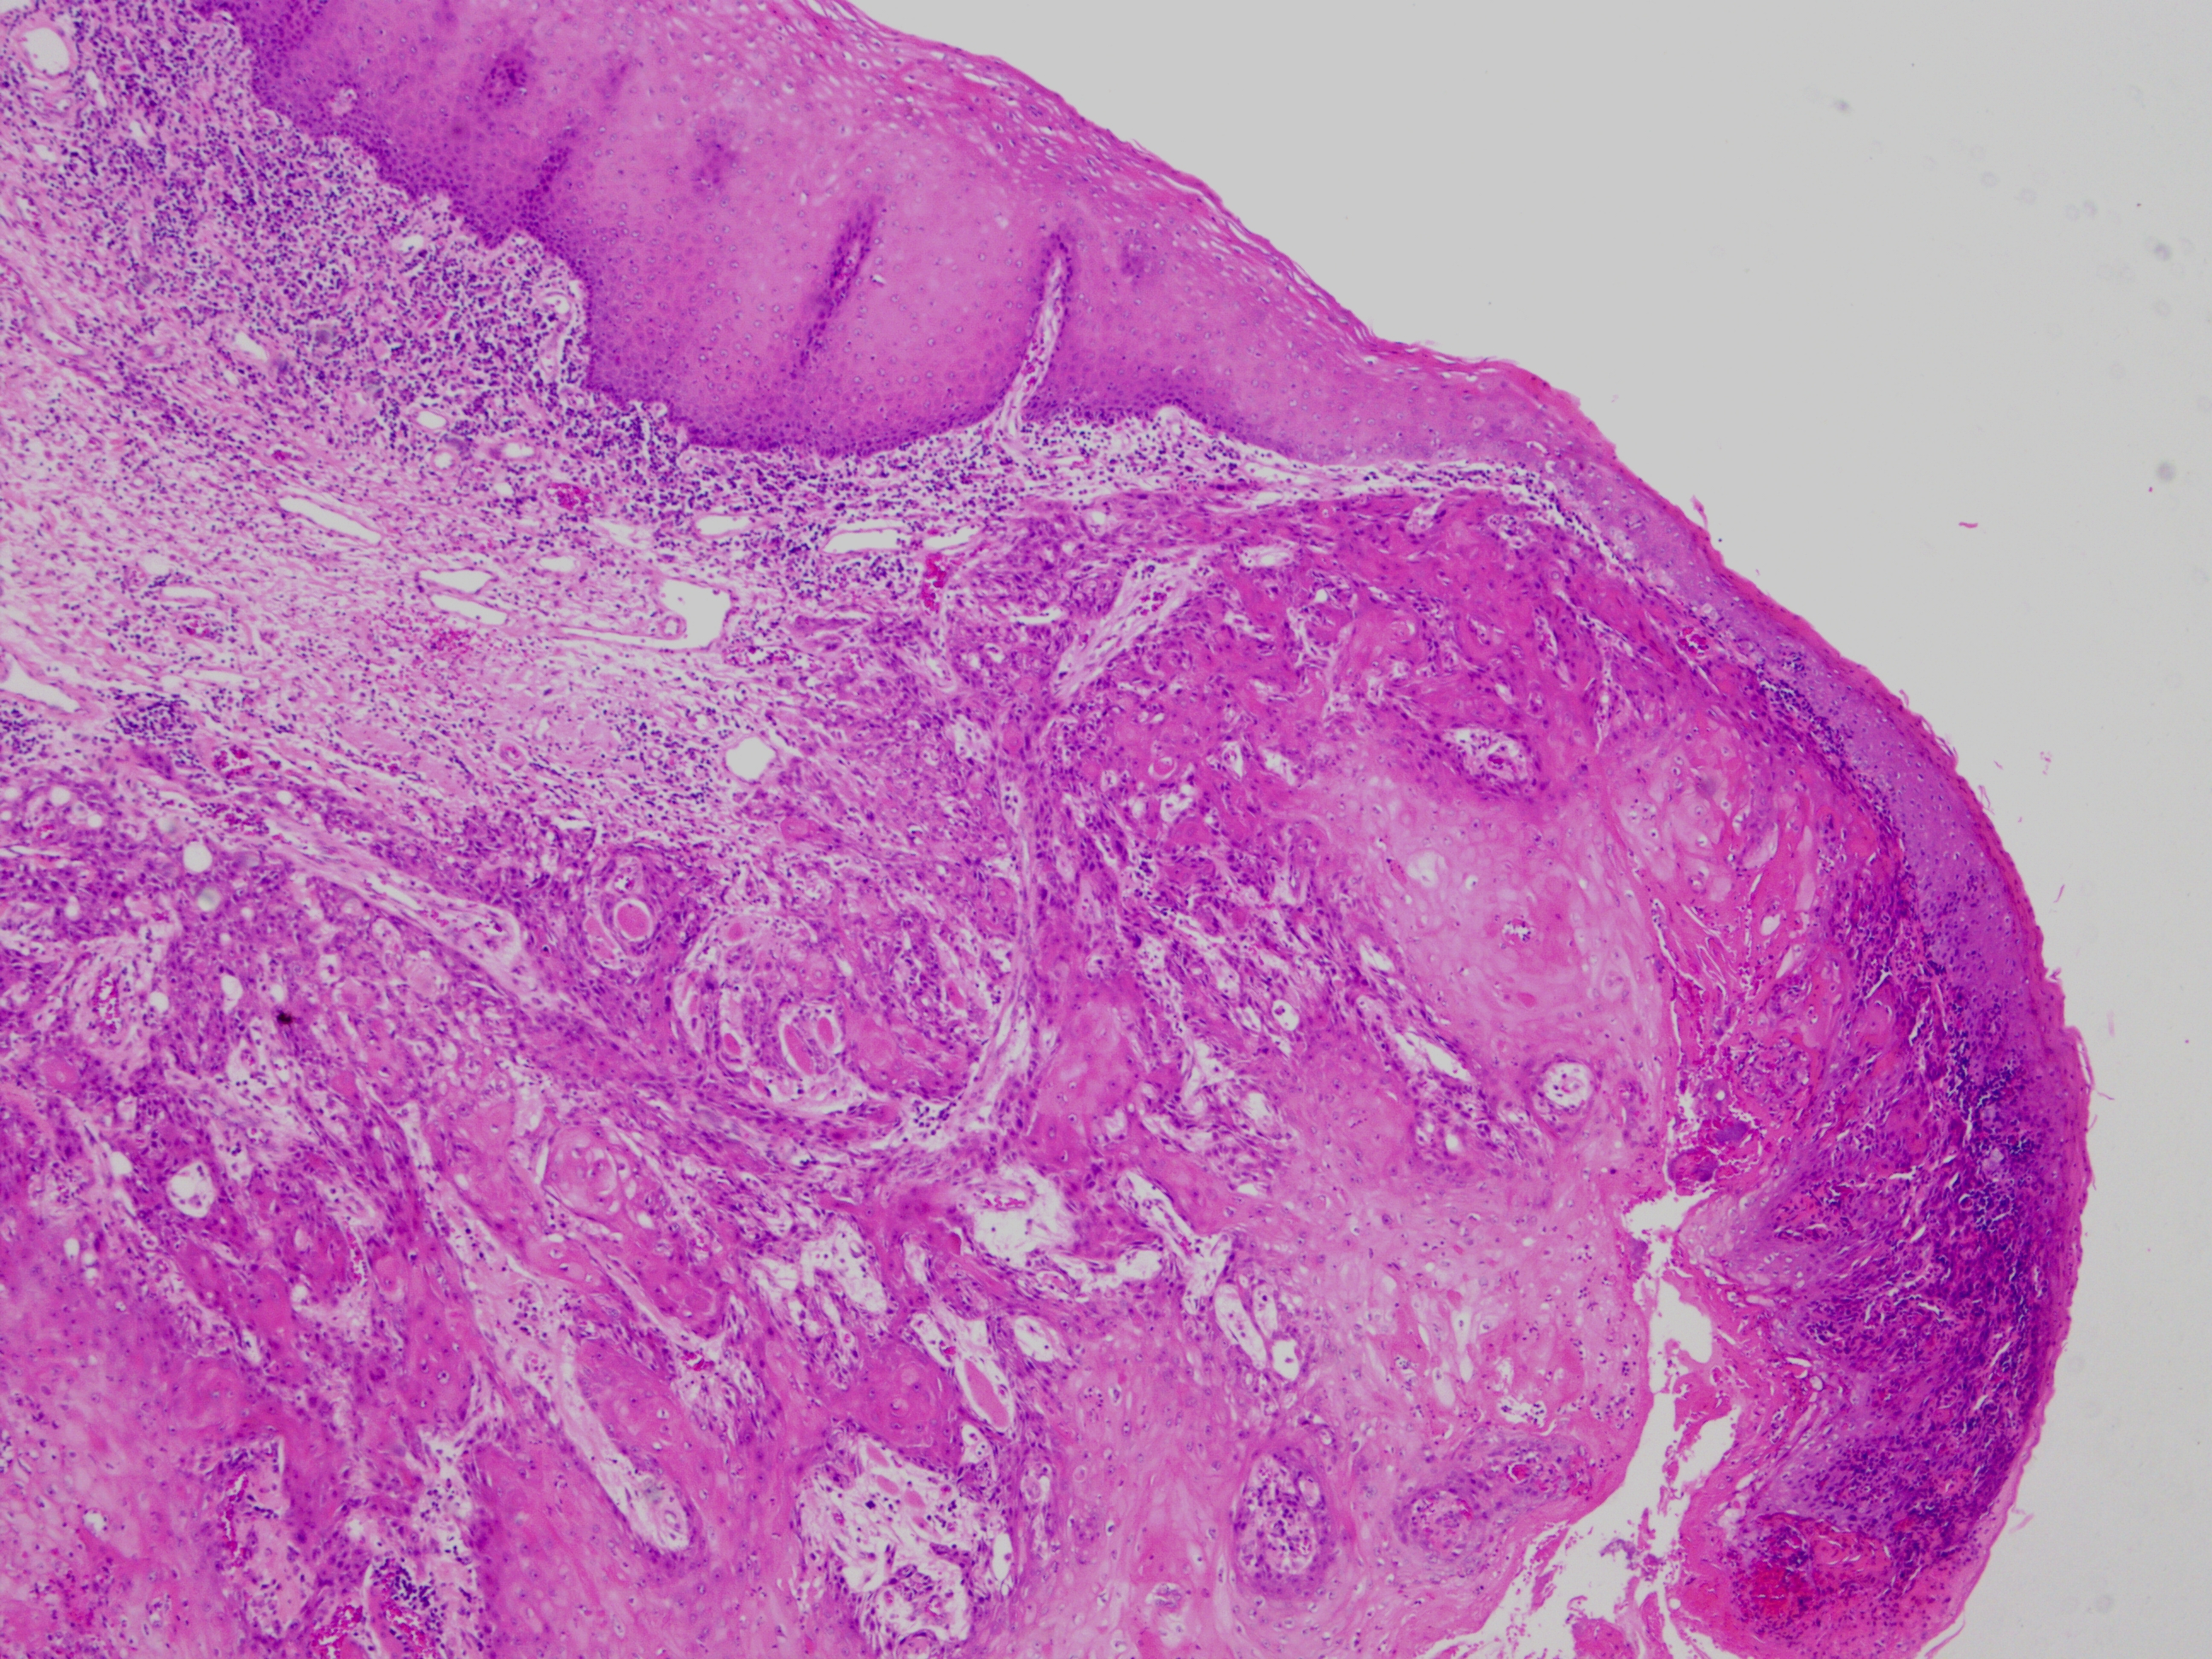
Image 1: H&E stain, original magnification ×40.
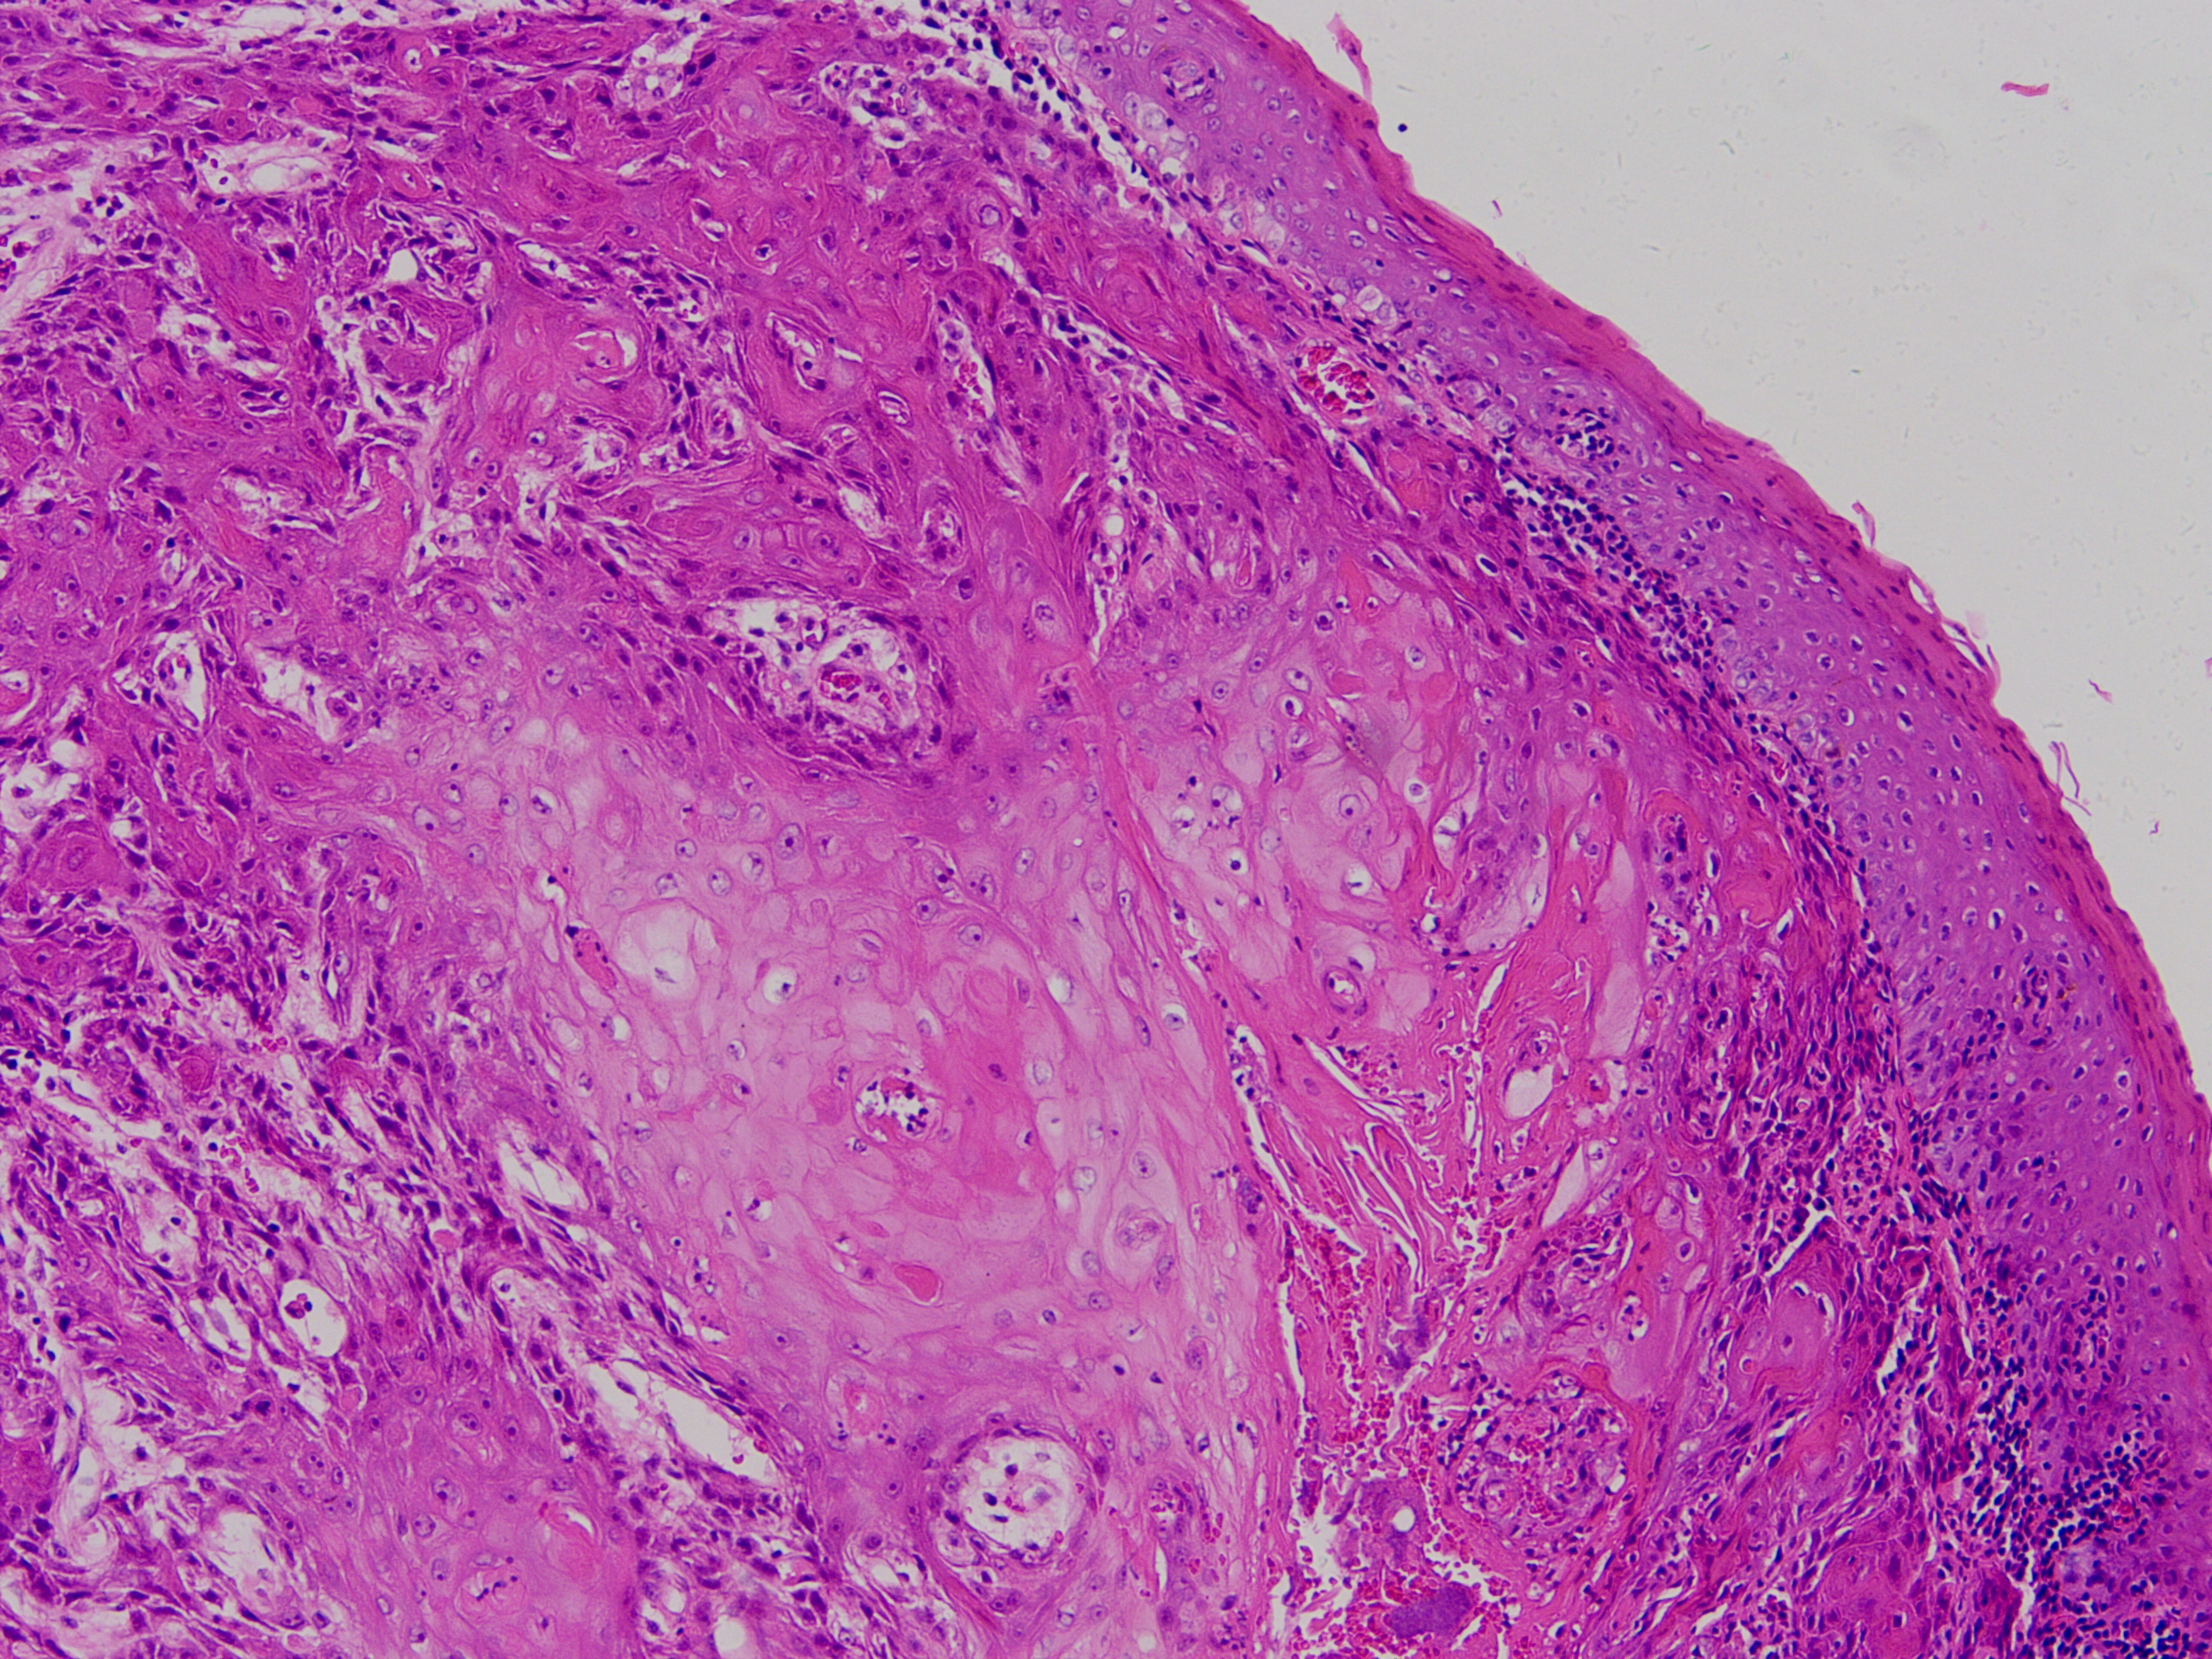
Image 2: H&E stain, original magnification ×100.
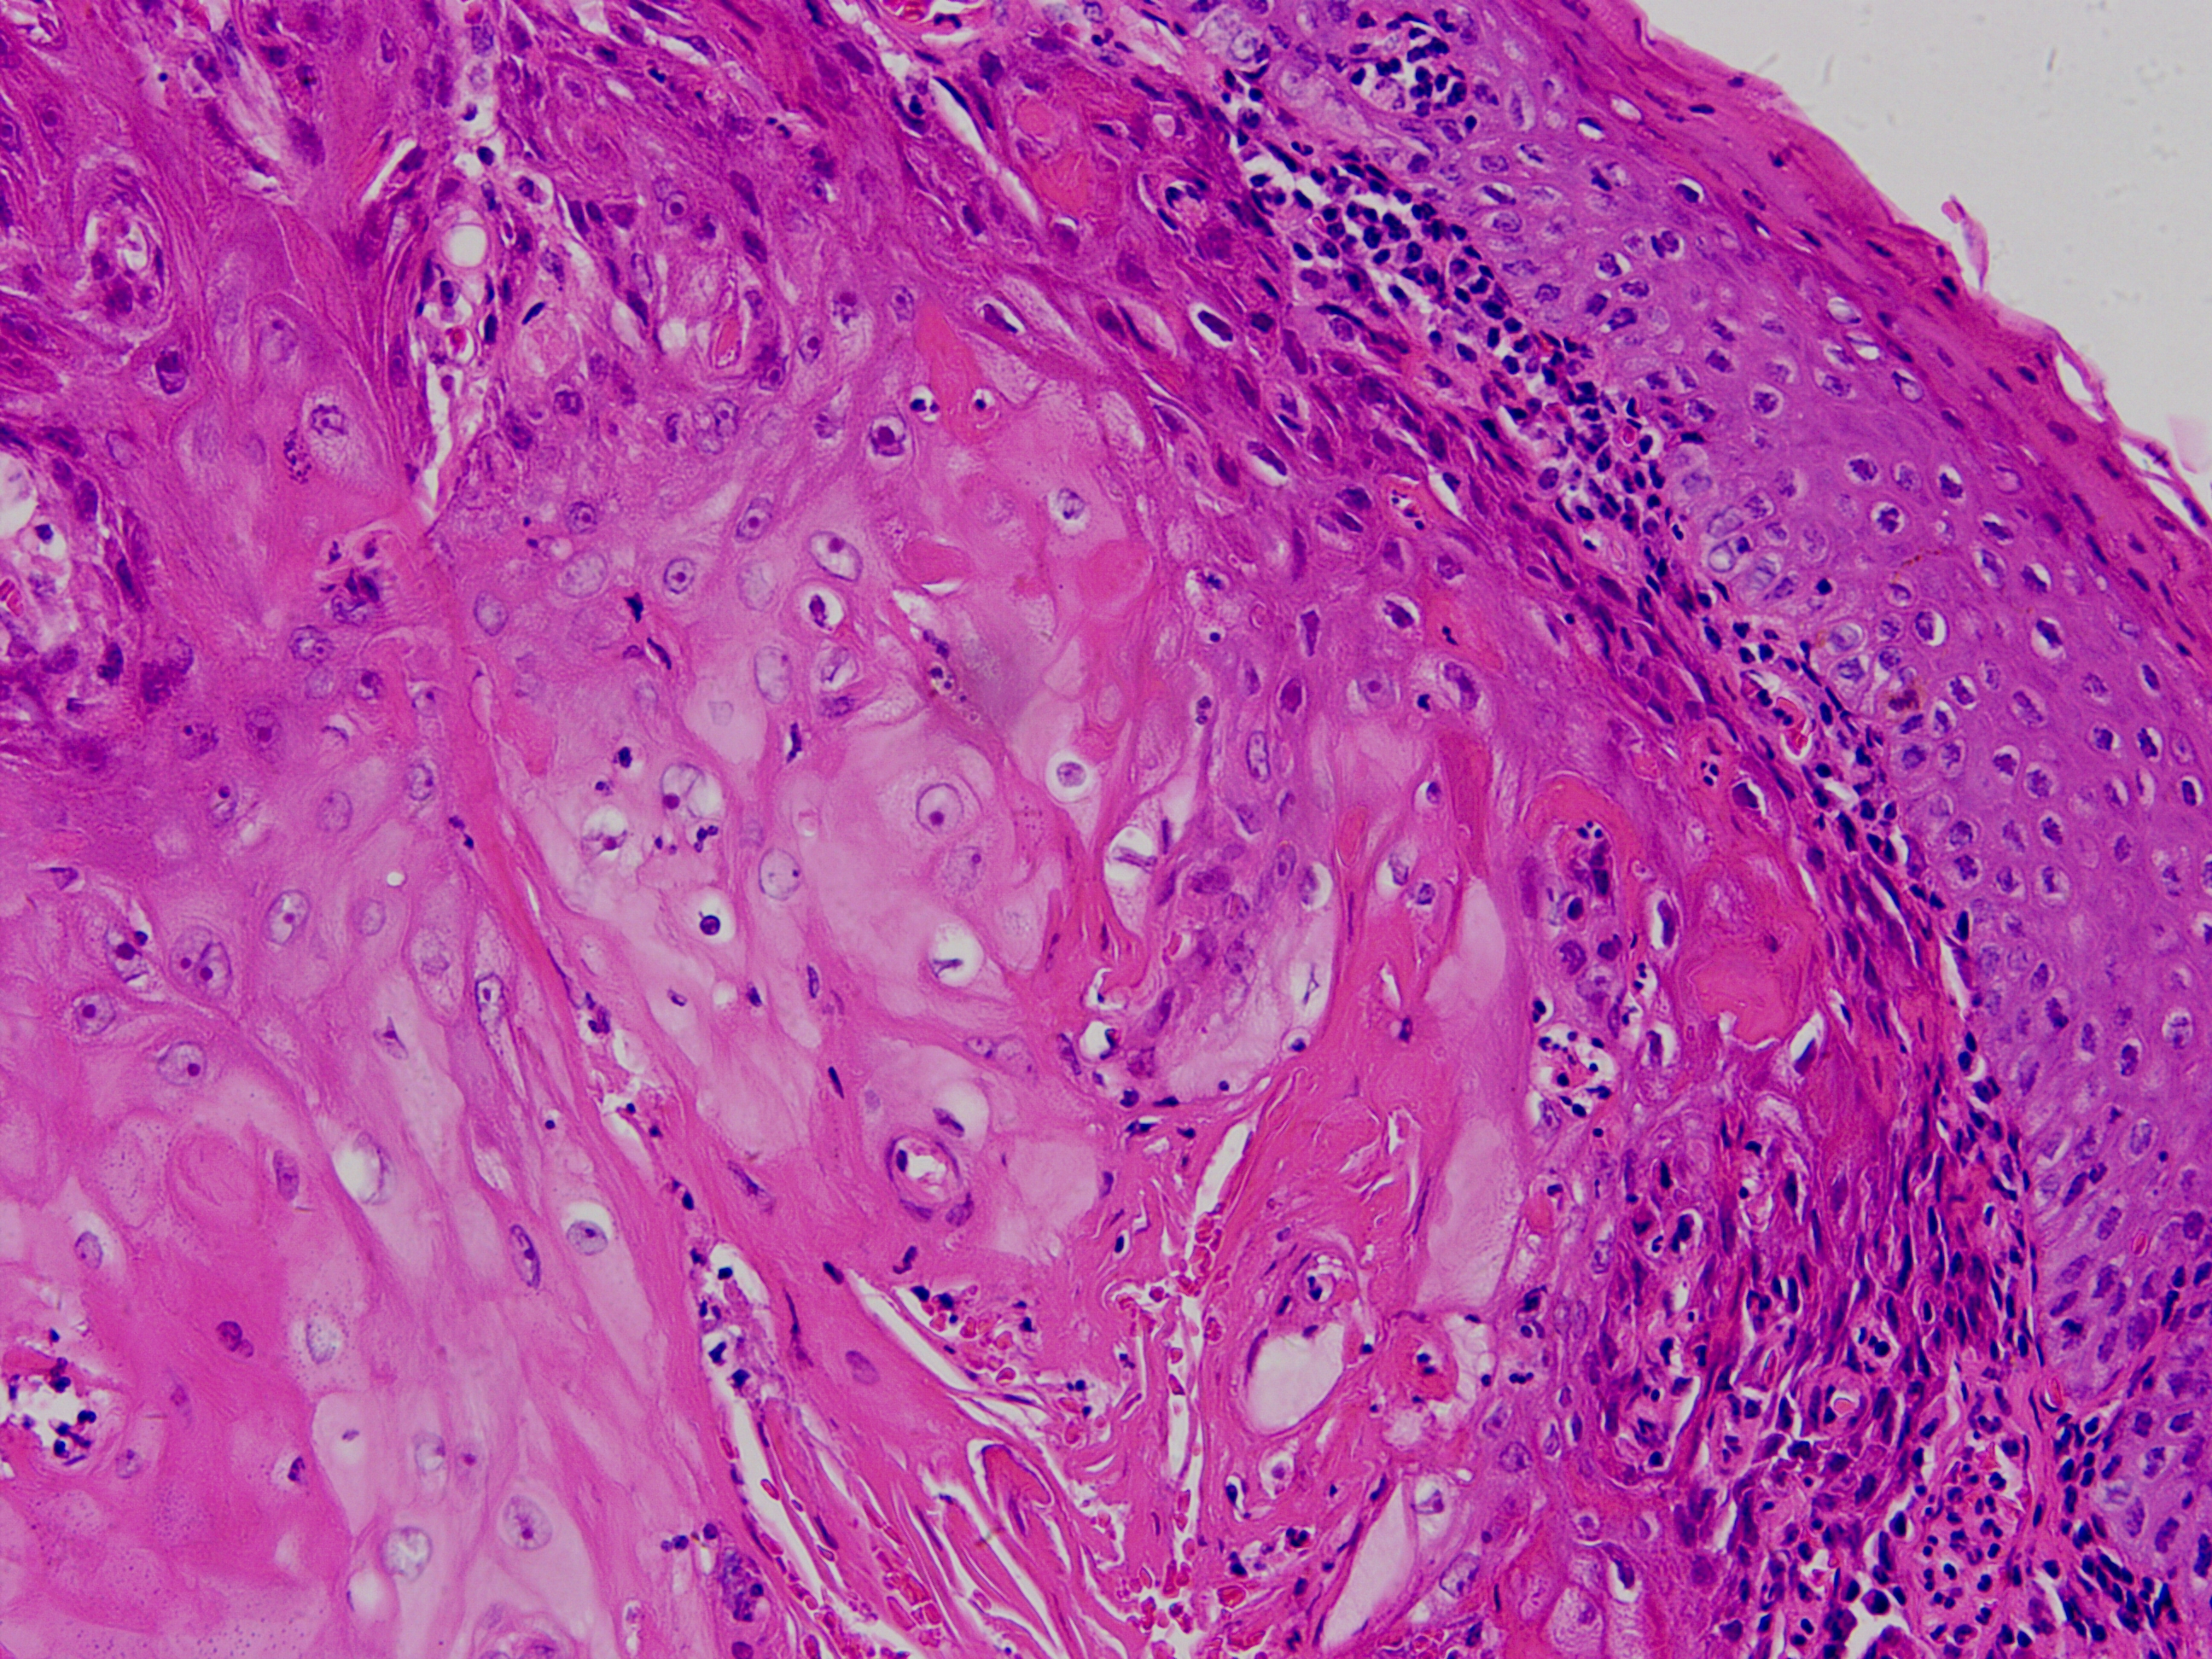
Image 3: H&E stain, original magnification ×200.
Histology of a lesion of the oropharynx or palate (H&E). The pathologist photographed the tumor.
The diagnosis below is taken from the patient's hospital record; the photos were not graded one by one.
Pathology gave a diagnosis of squamous cell carcinoma (SCC), well differentiated.